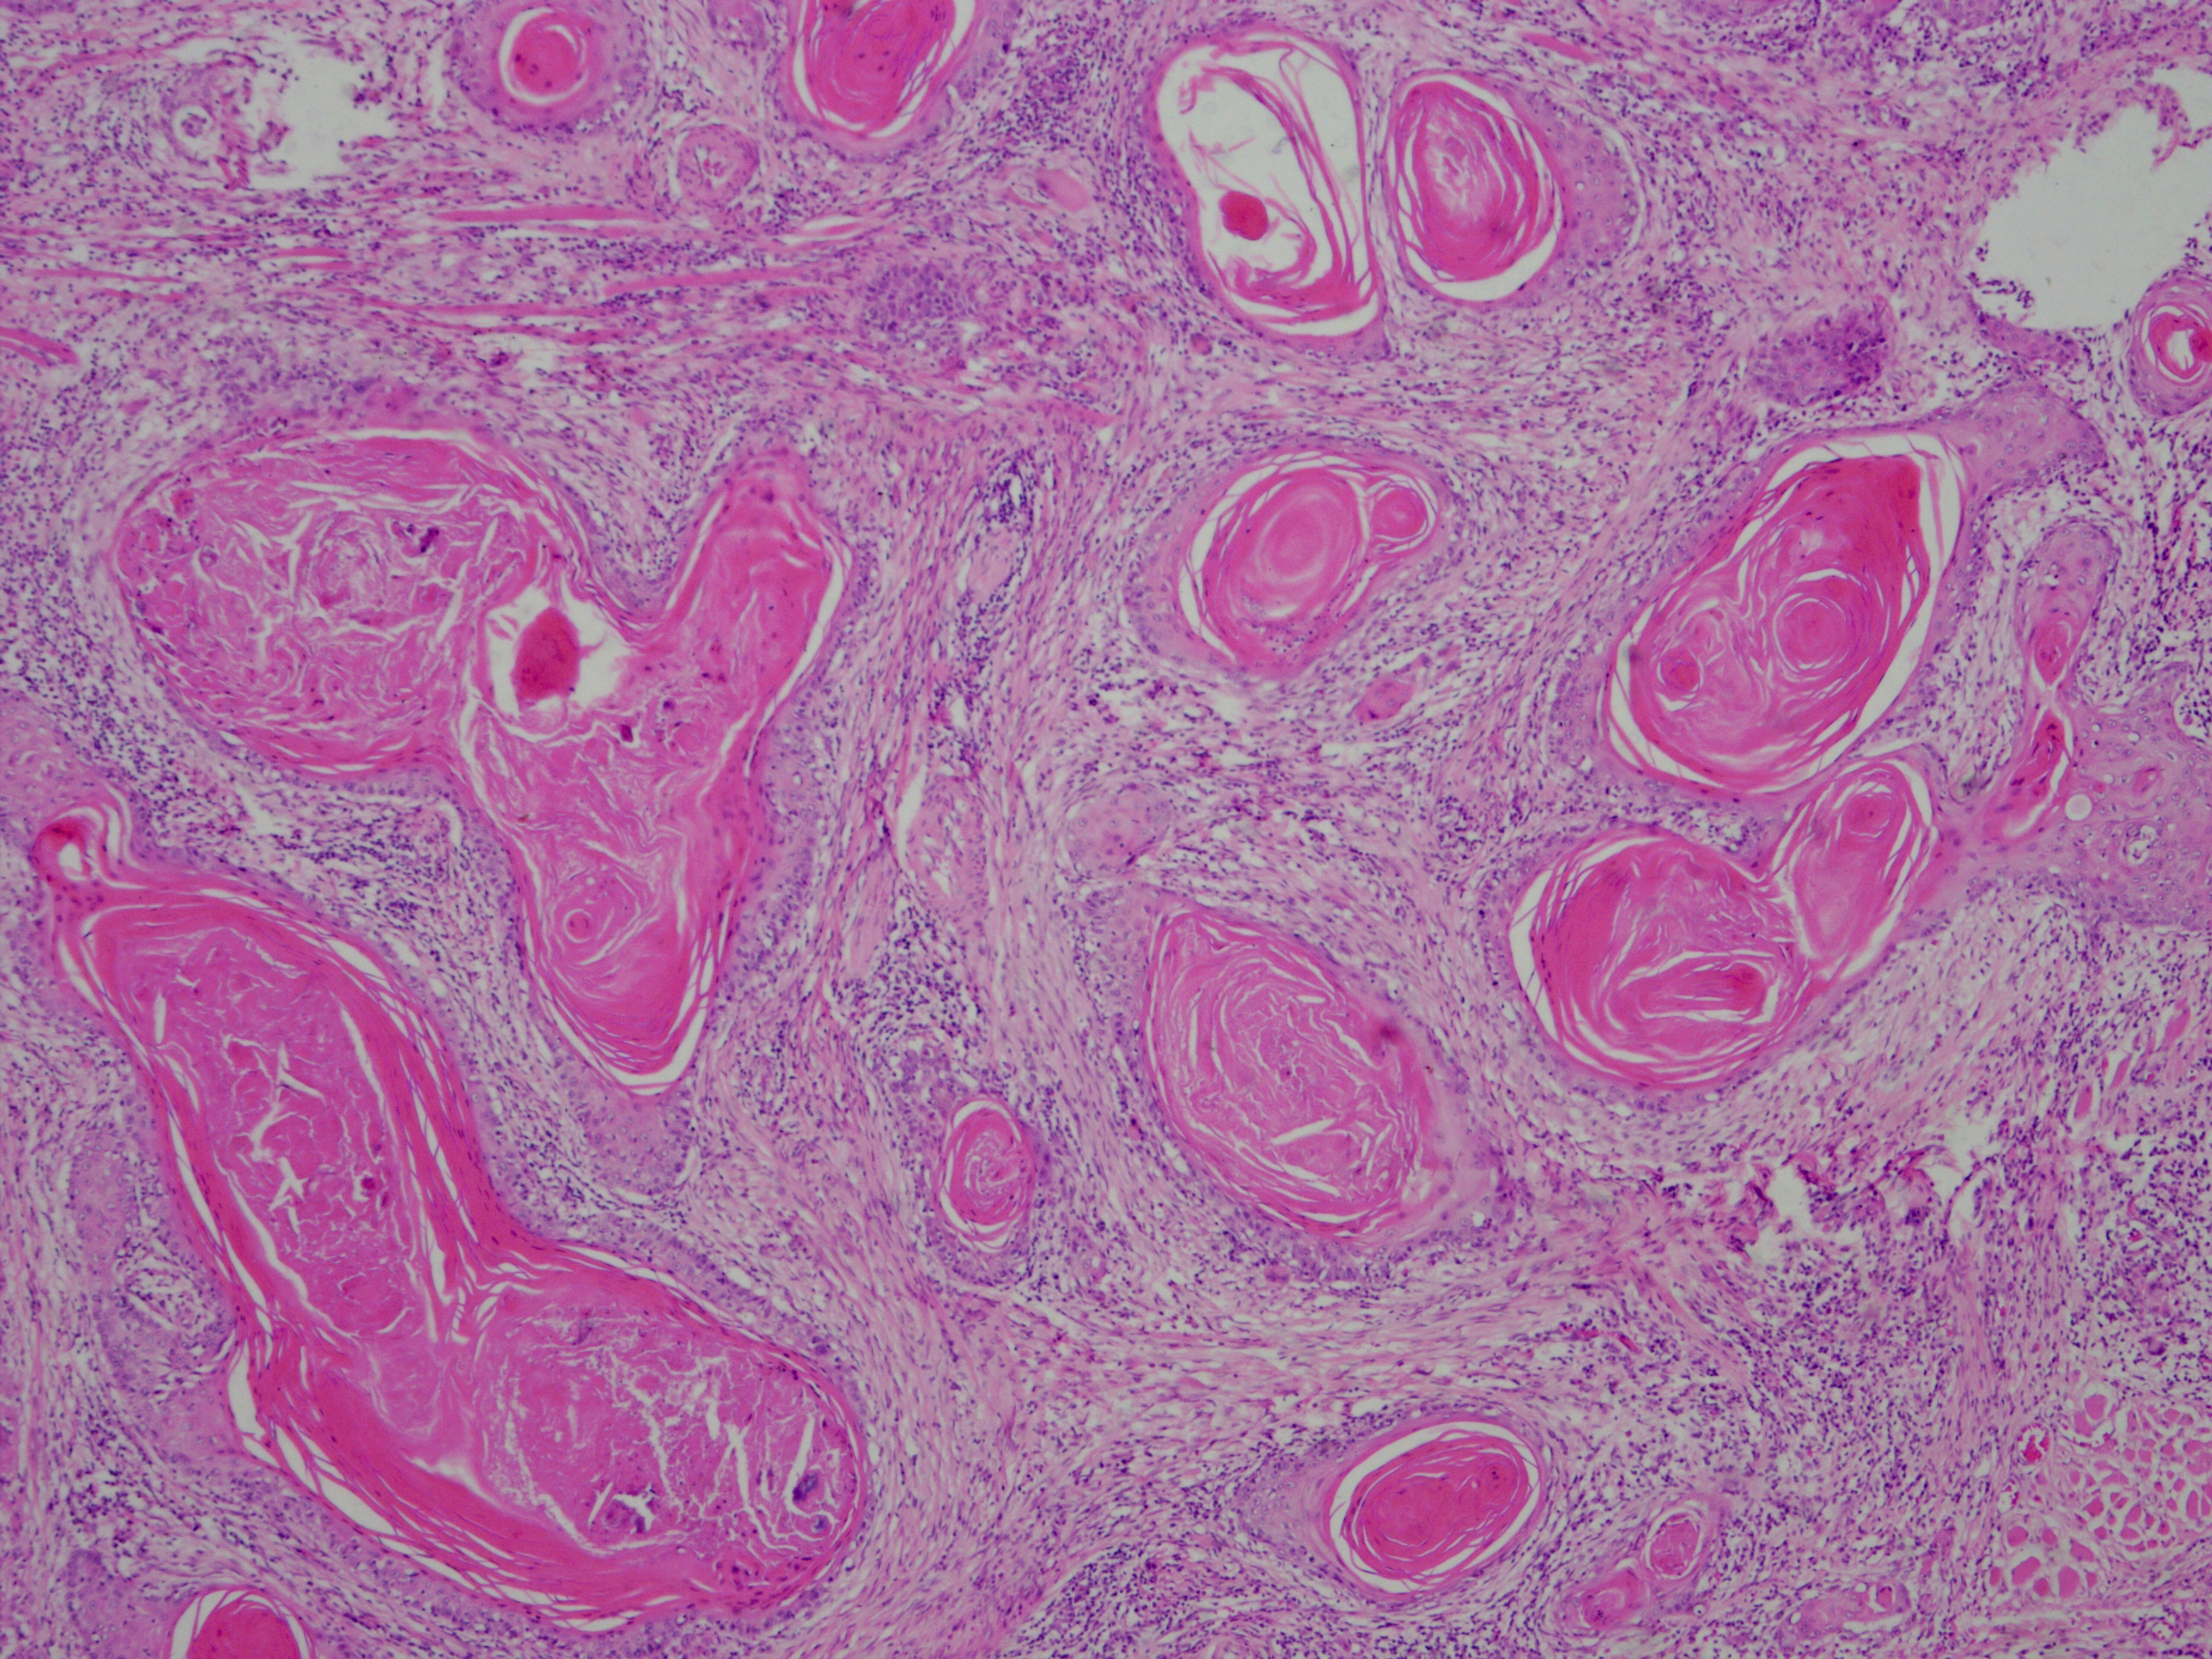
(H&E, original magnification x40)
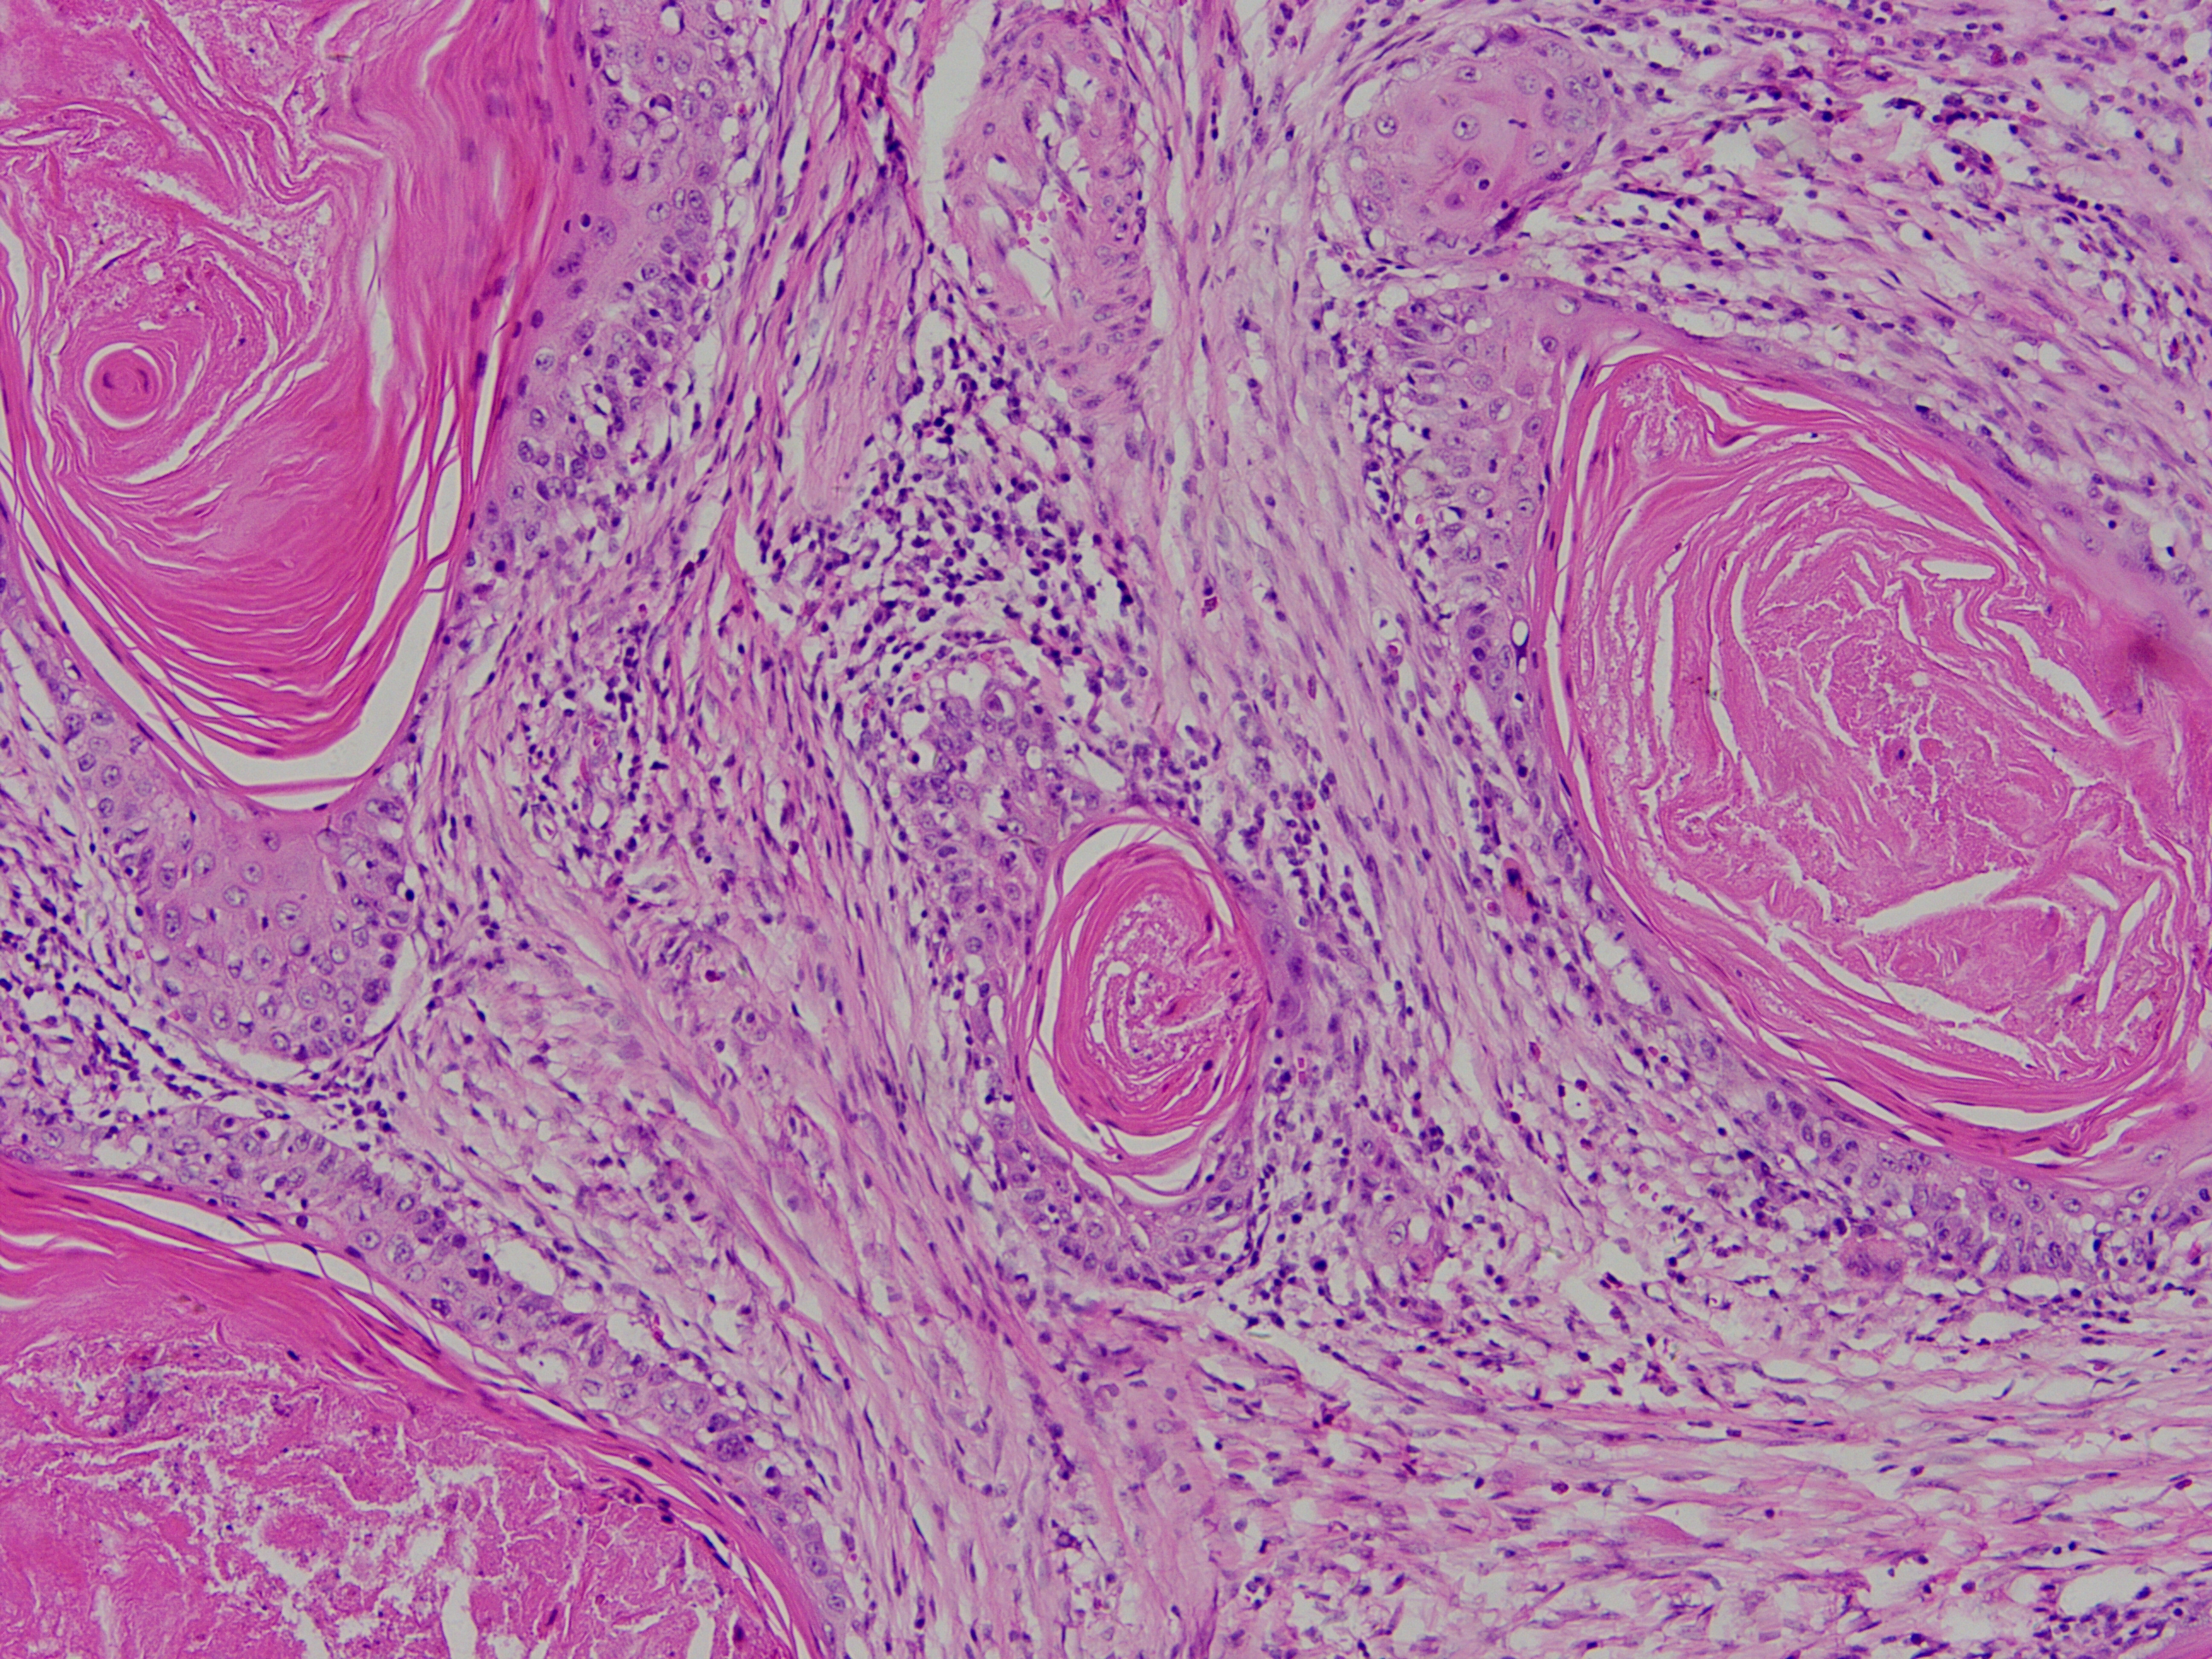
(H&E, original magnification x100)
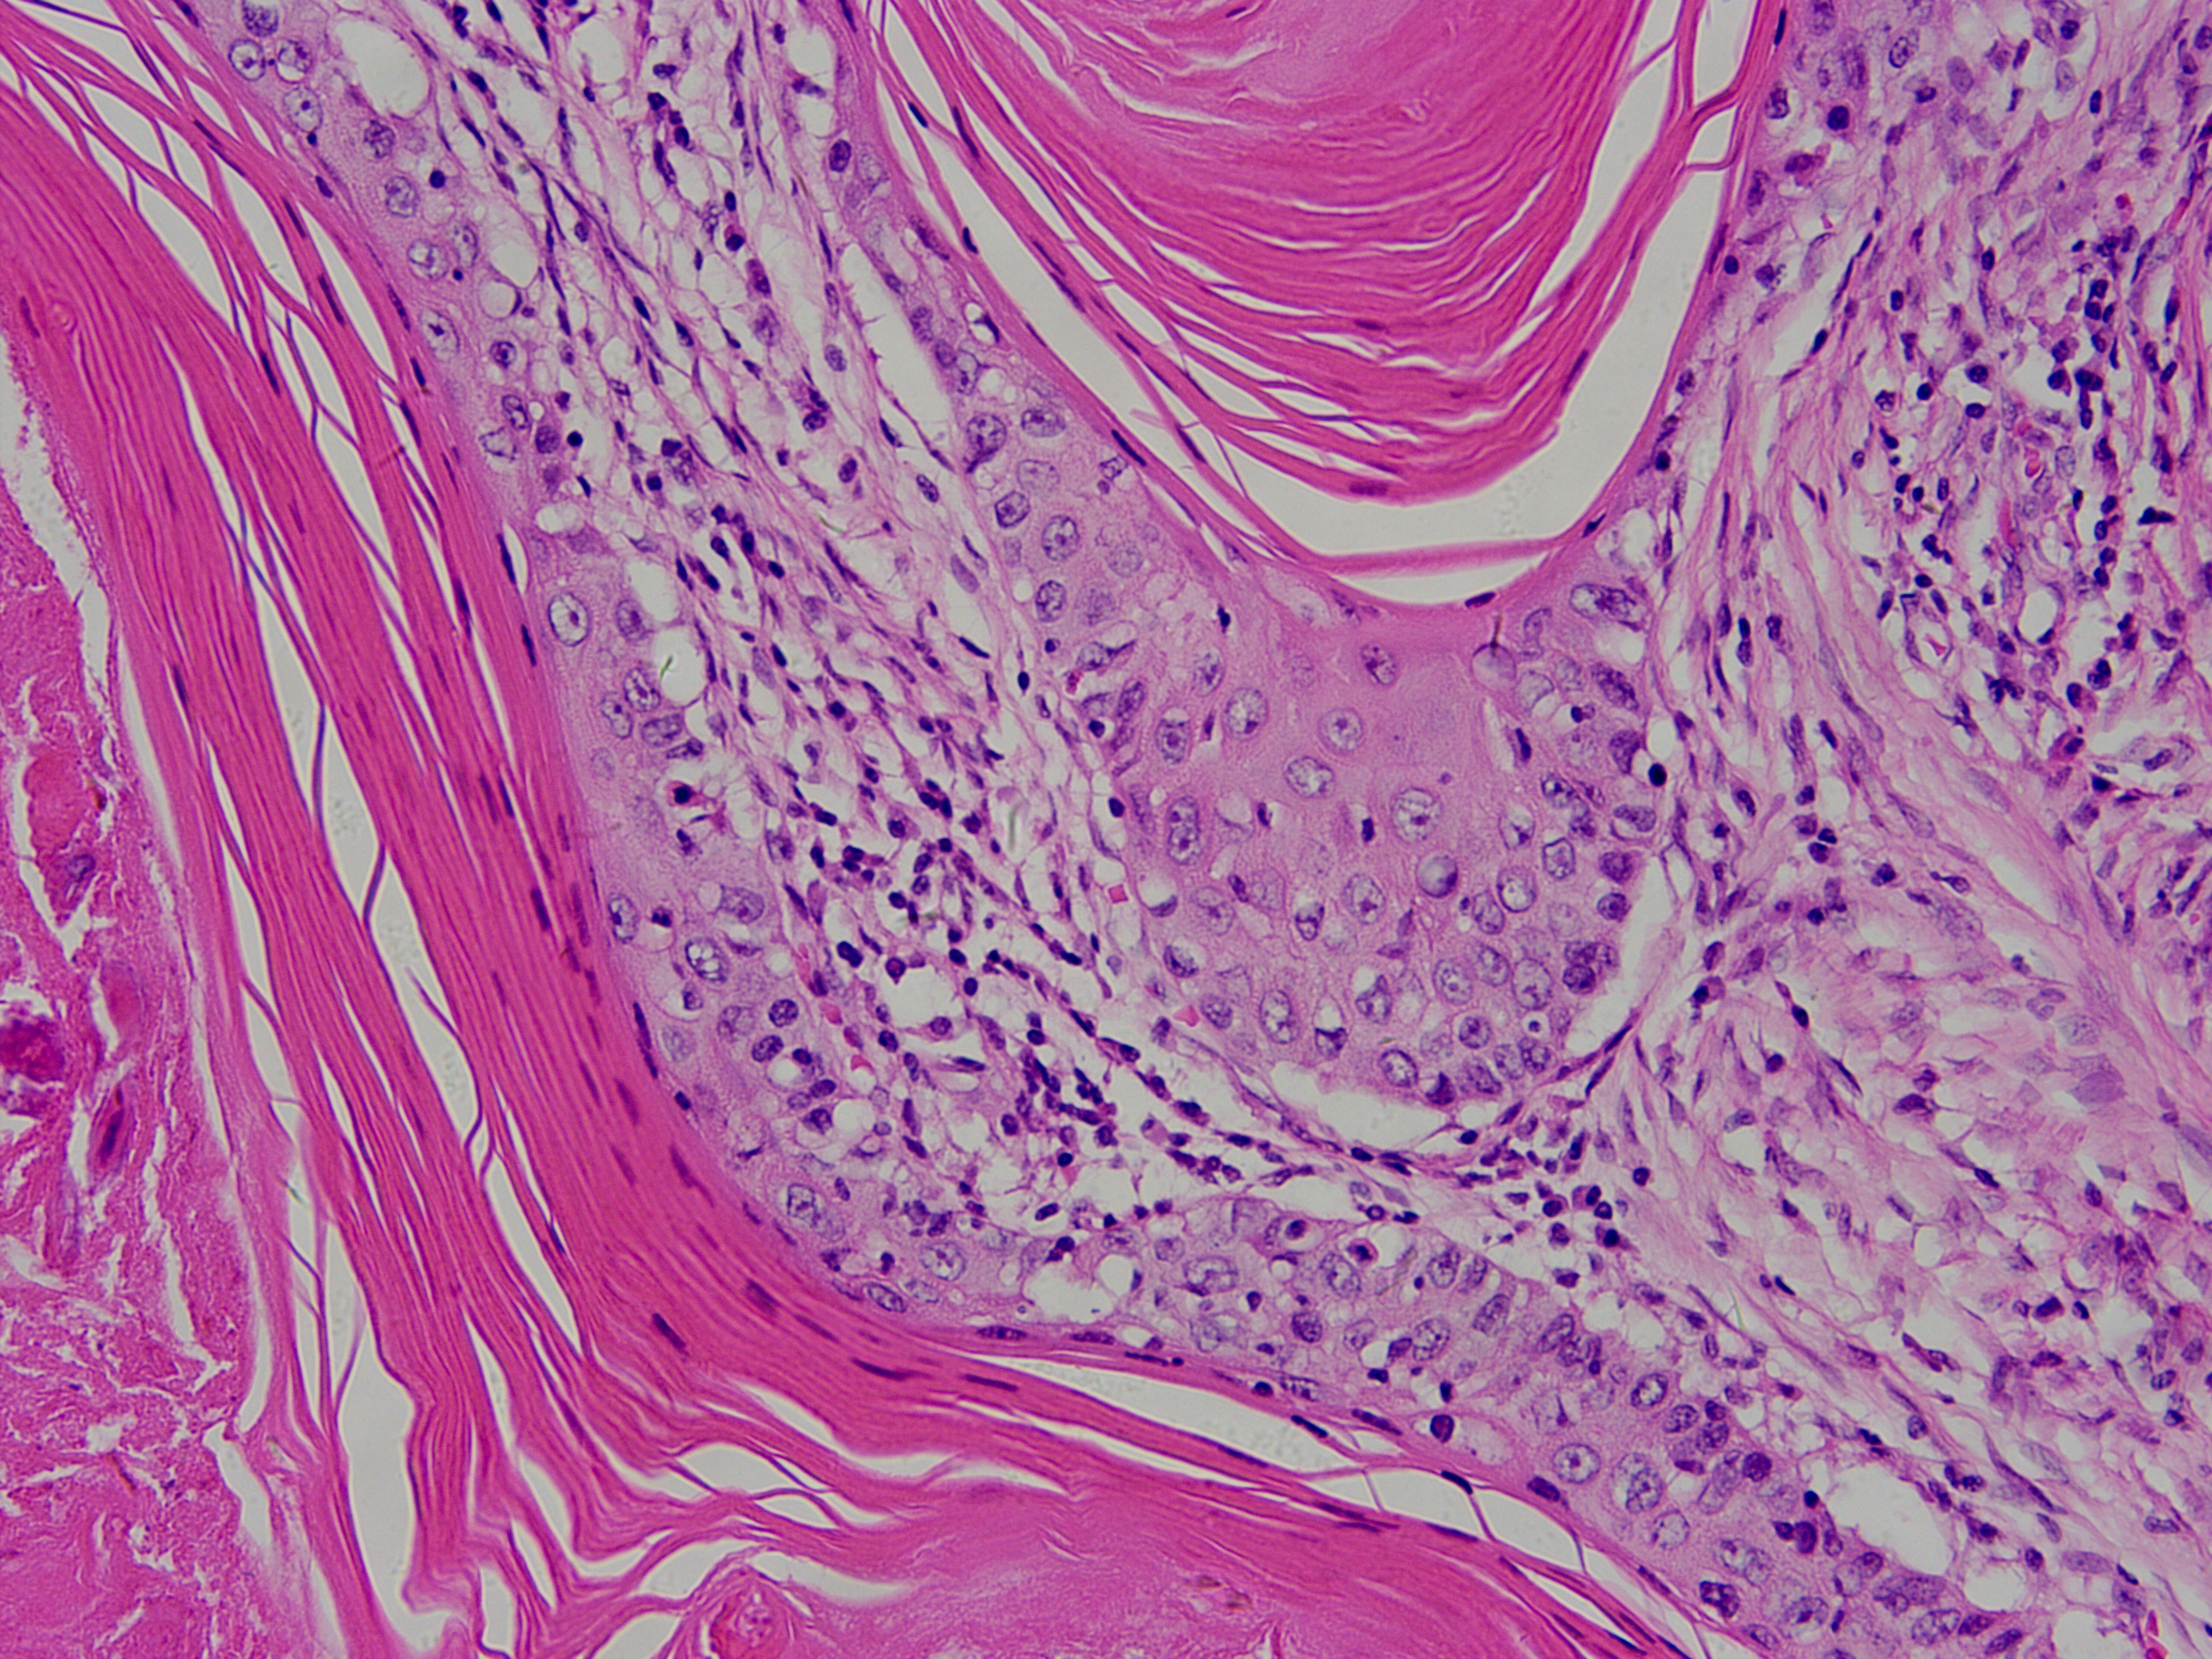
(H&E, original magnification x200)
Formalin-fixed, paraffin-embedded tissue from the tongue, stained with H&E; three views of one area from the center of the lesion.
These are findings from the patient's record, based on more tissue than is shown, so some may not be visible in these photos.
Pathology gave a diagnosis of well differentiated oral squamous cell carcinoma. Recorded findings include metastasis to head and neck lymph nodes. The record does not list intravascular tumor emboli or perineural invasion (PNI). The record gives the resection margin as negative.